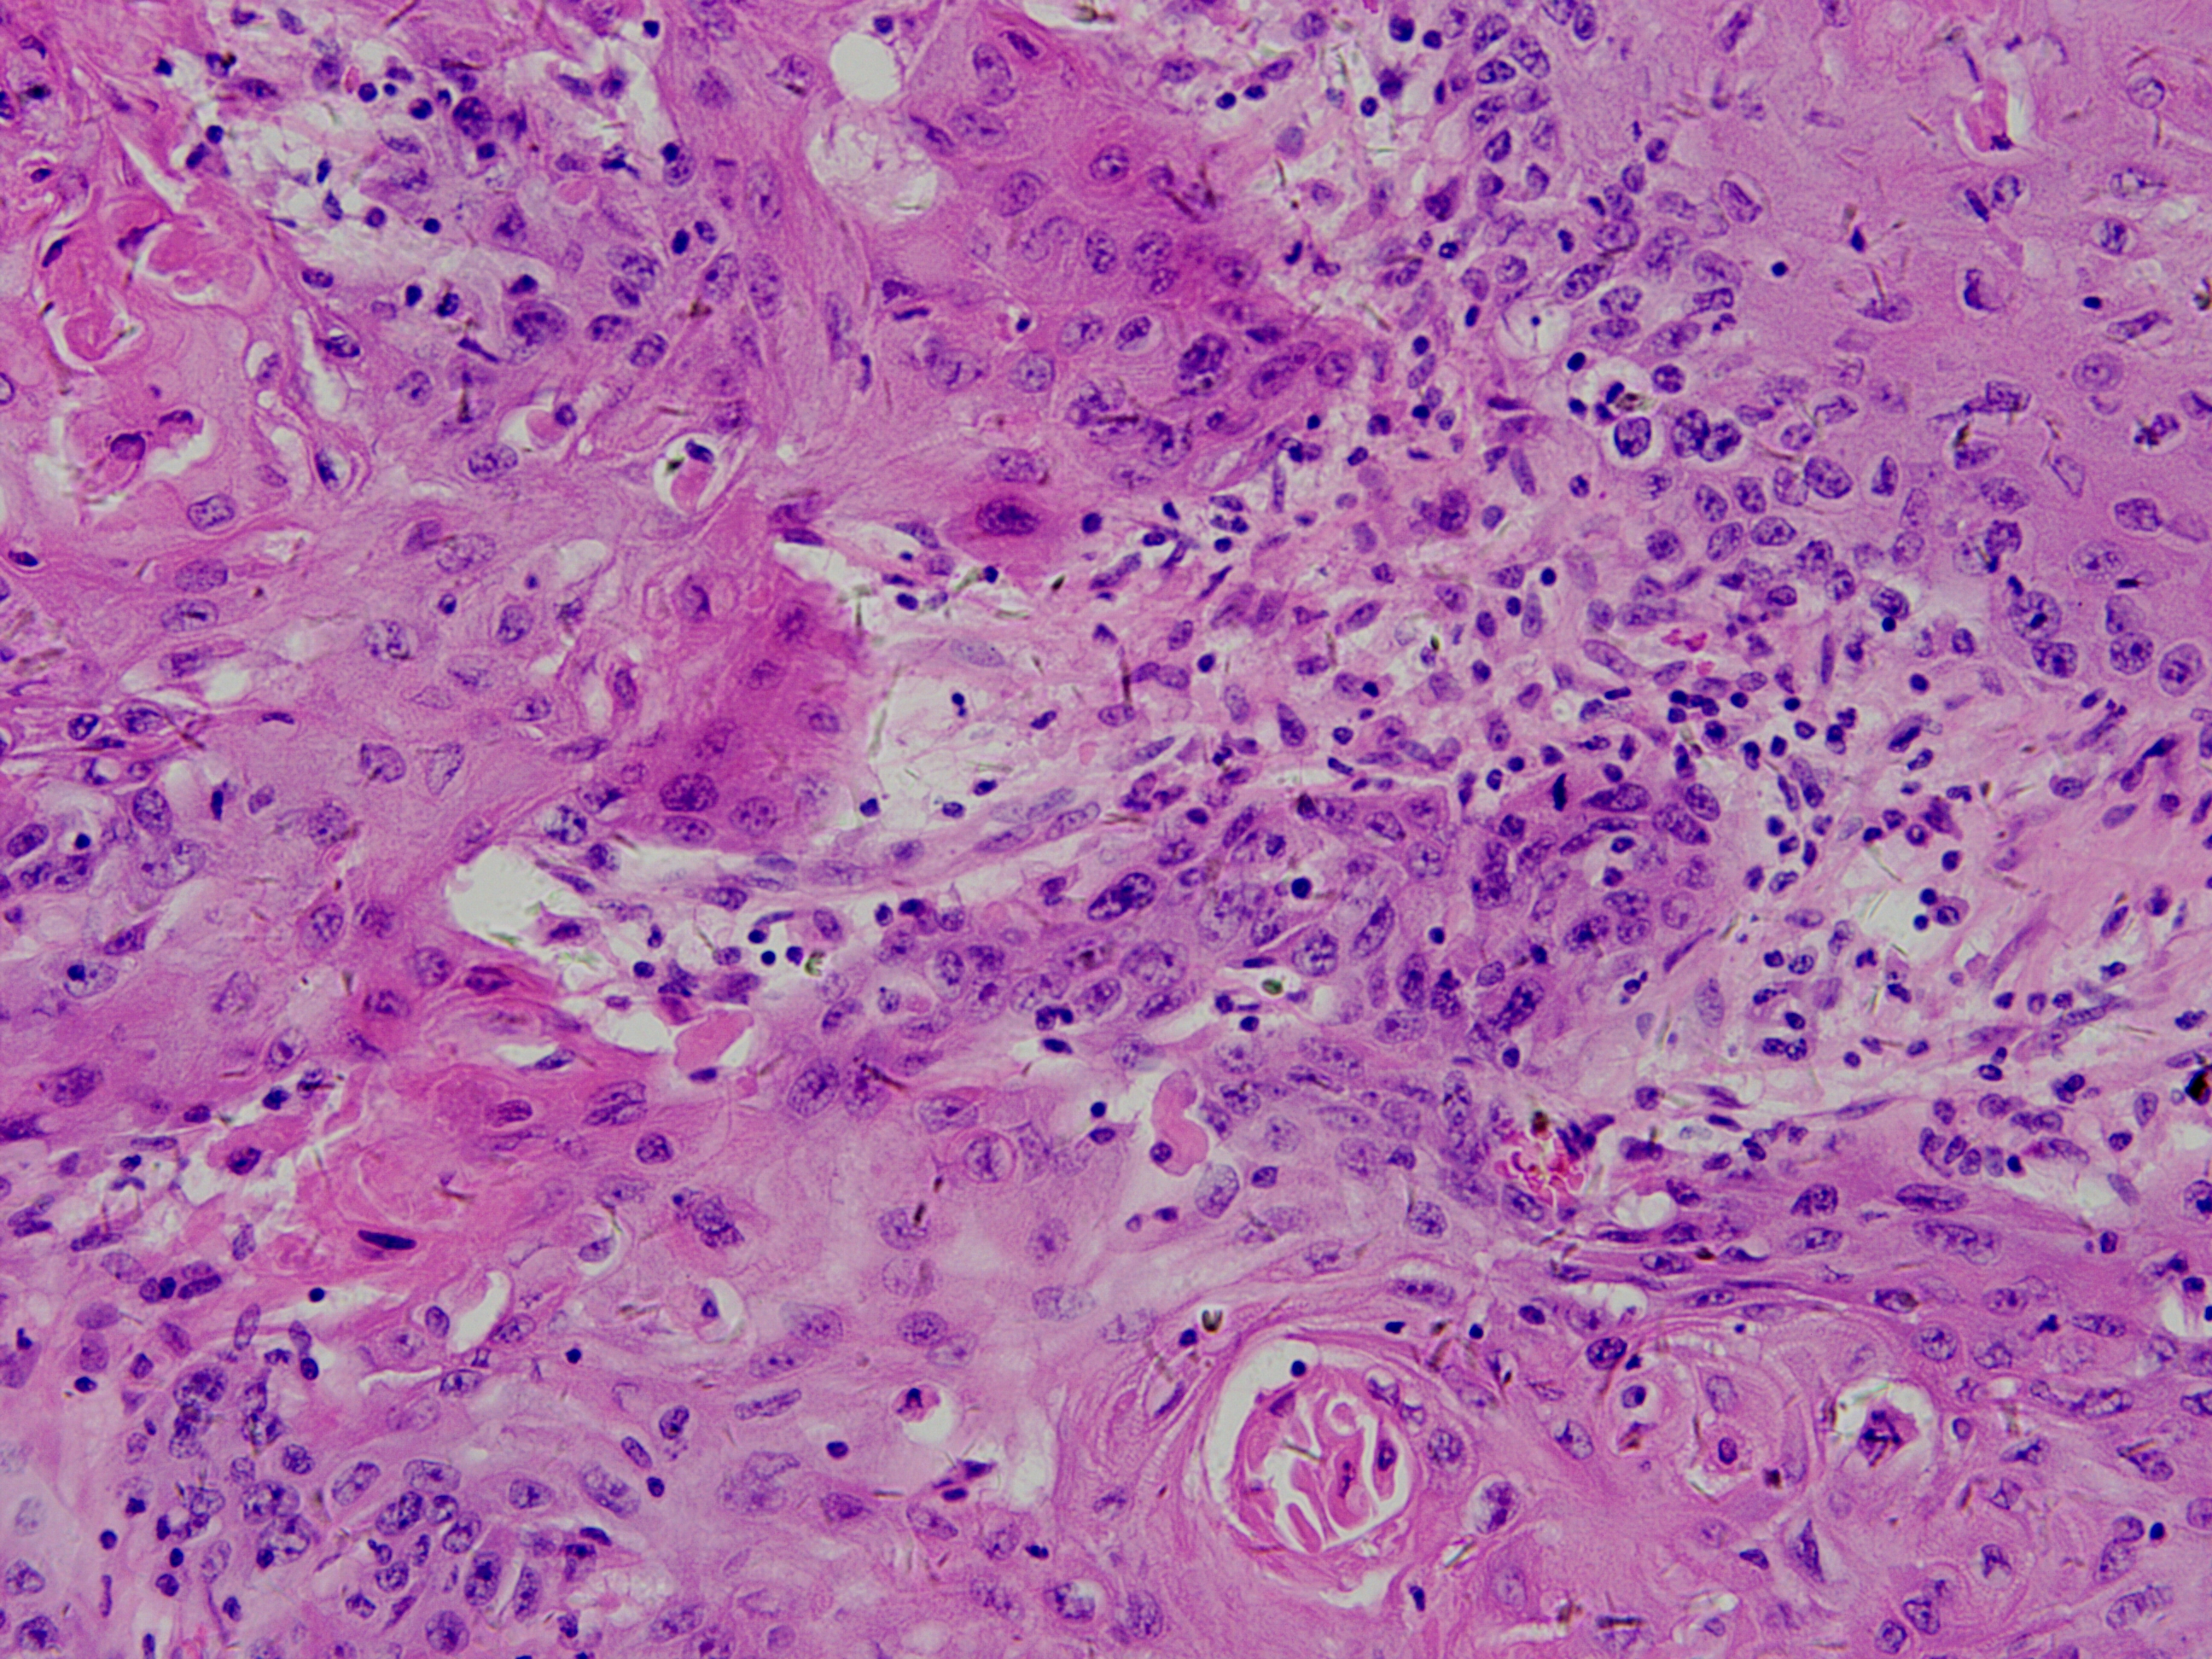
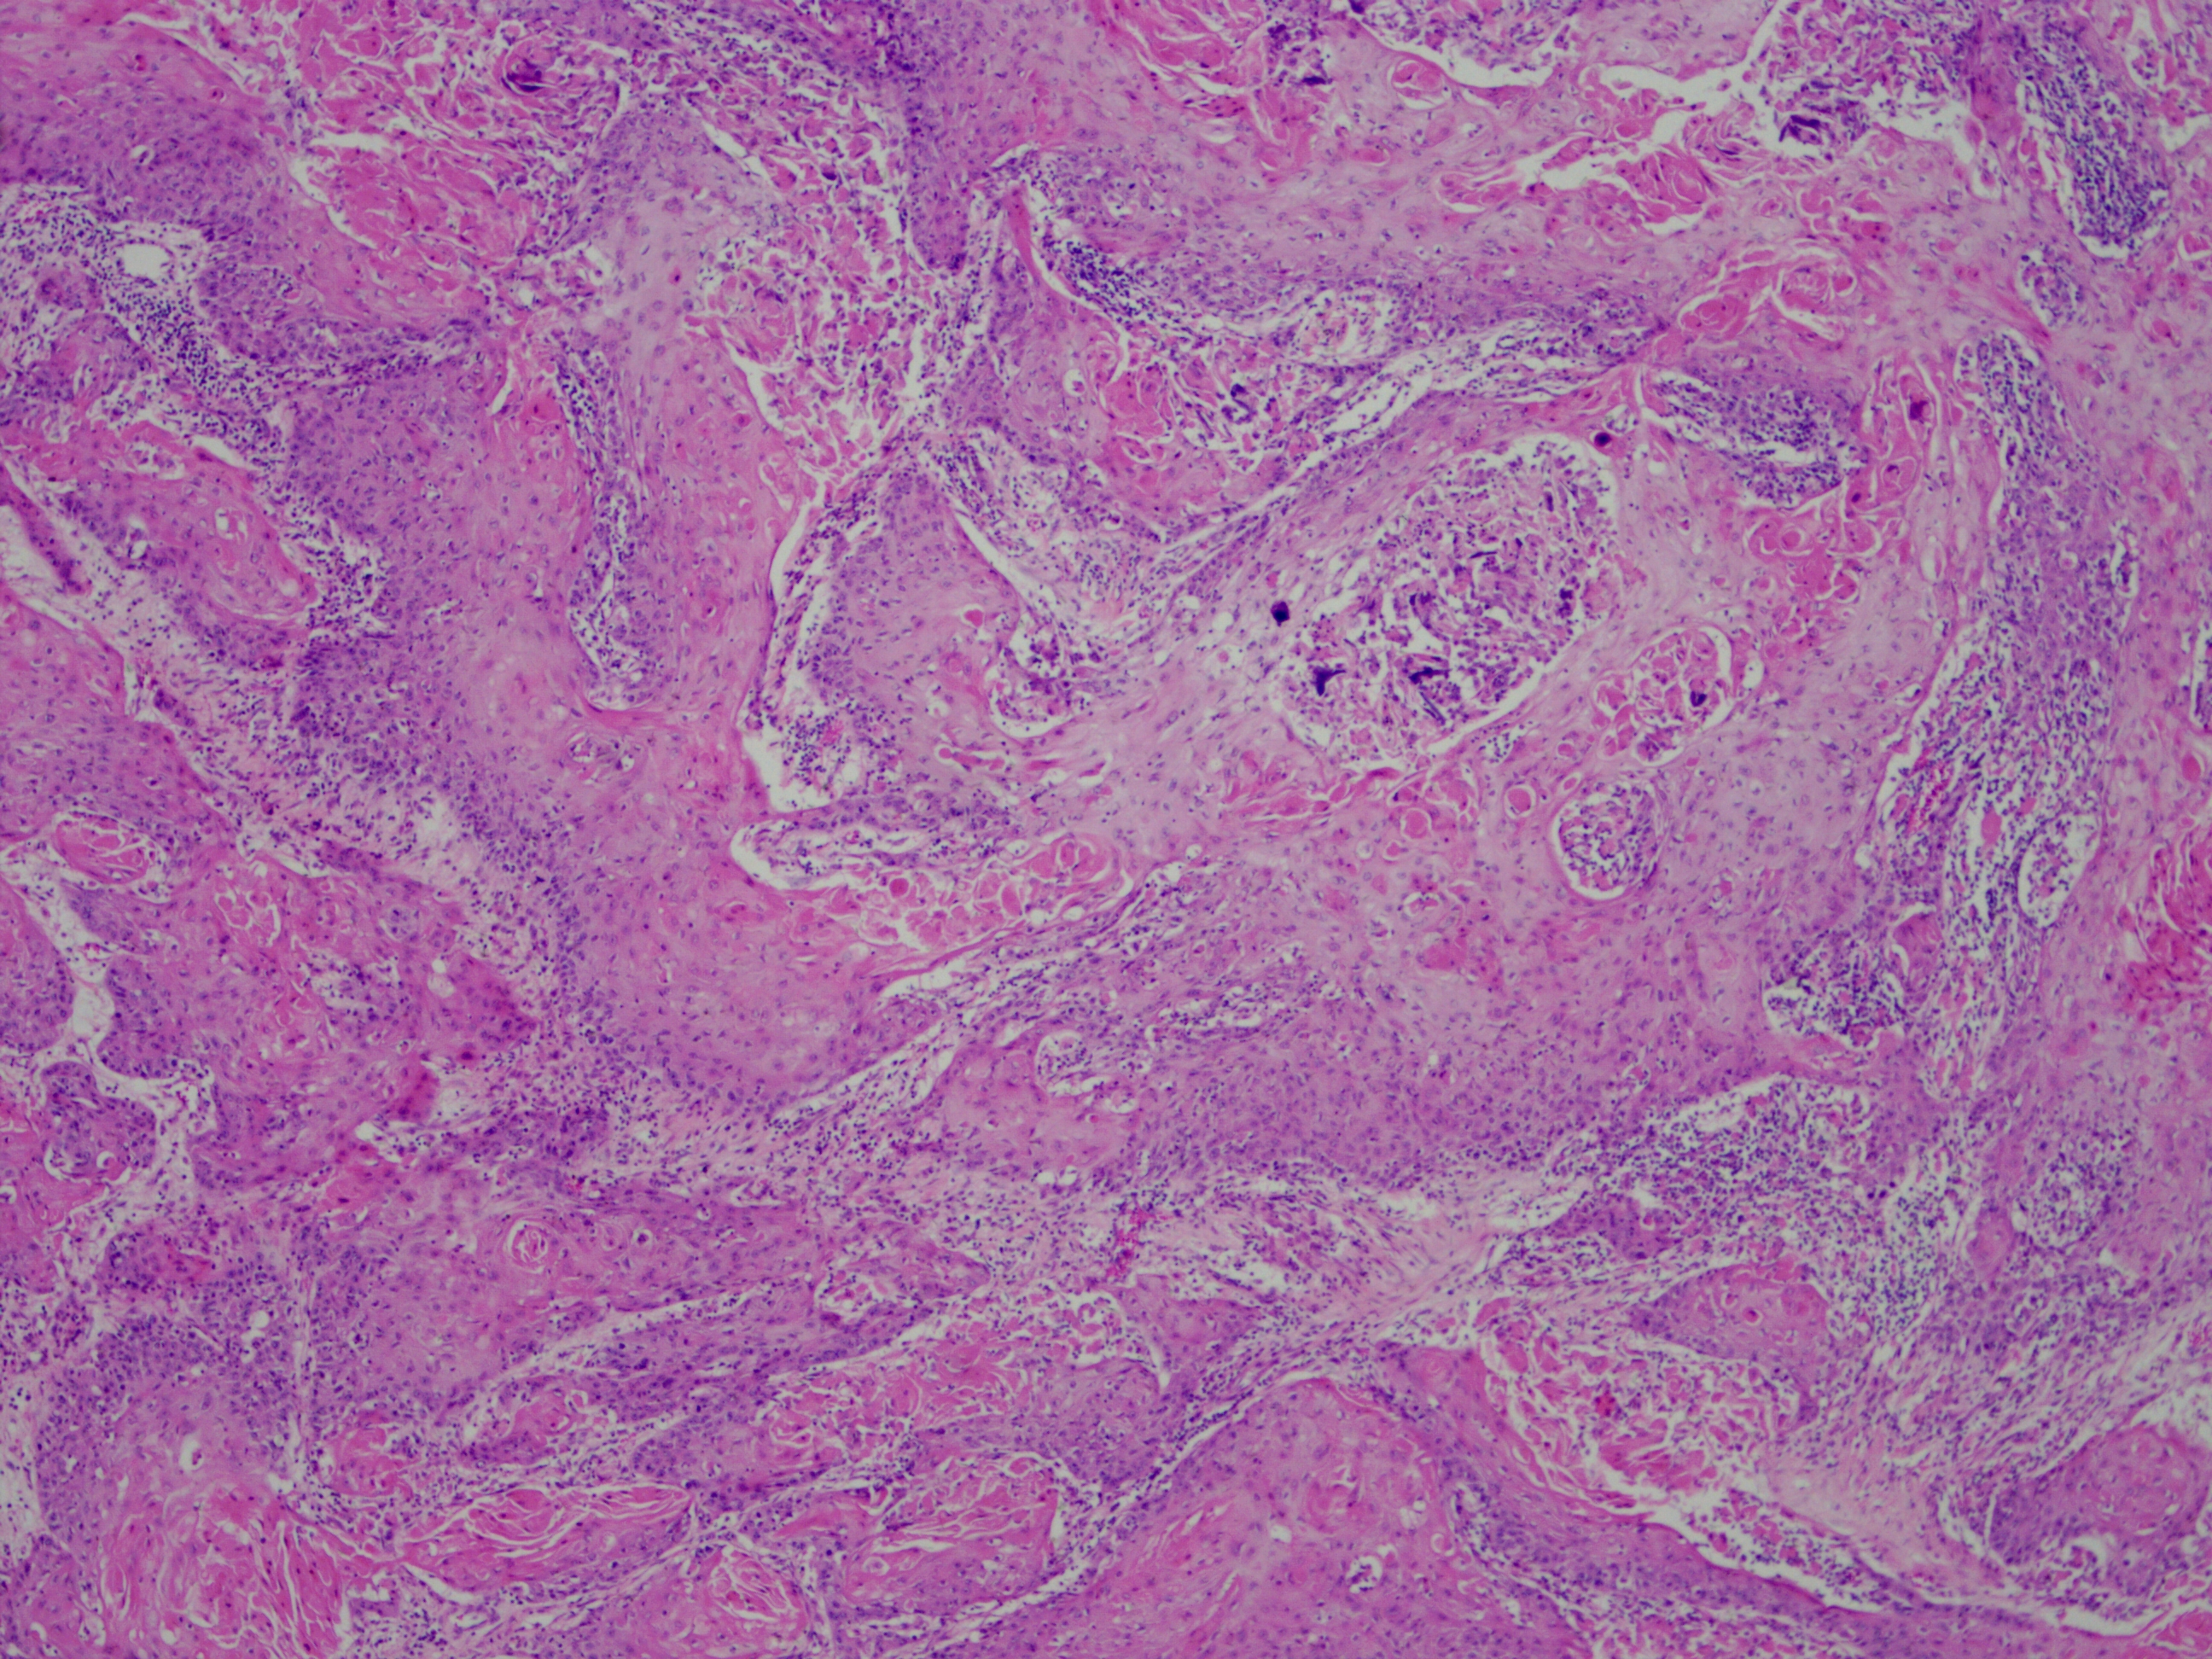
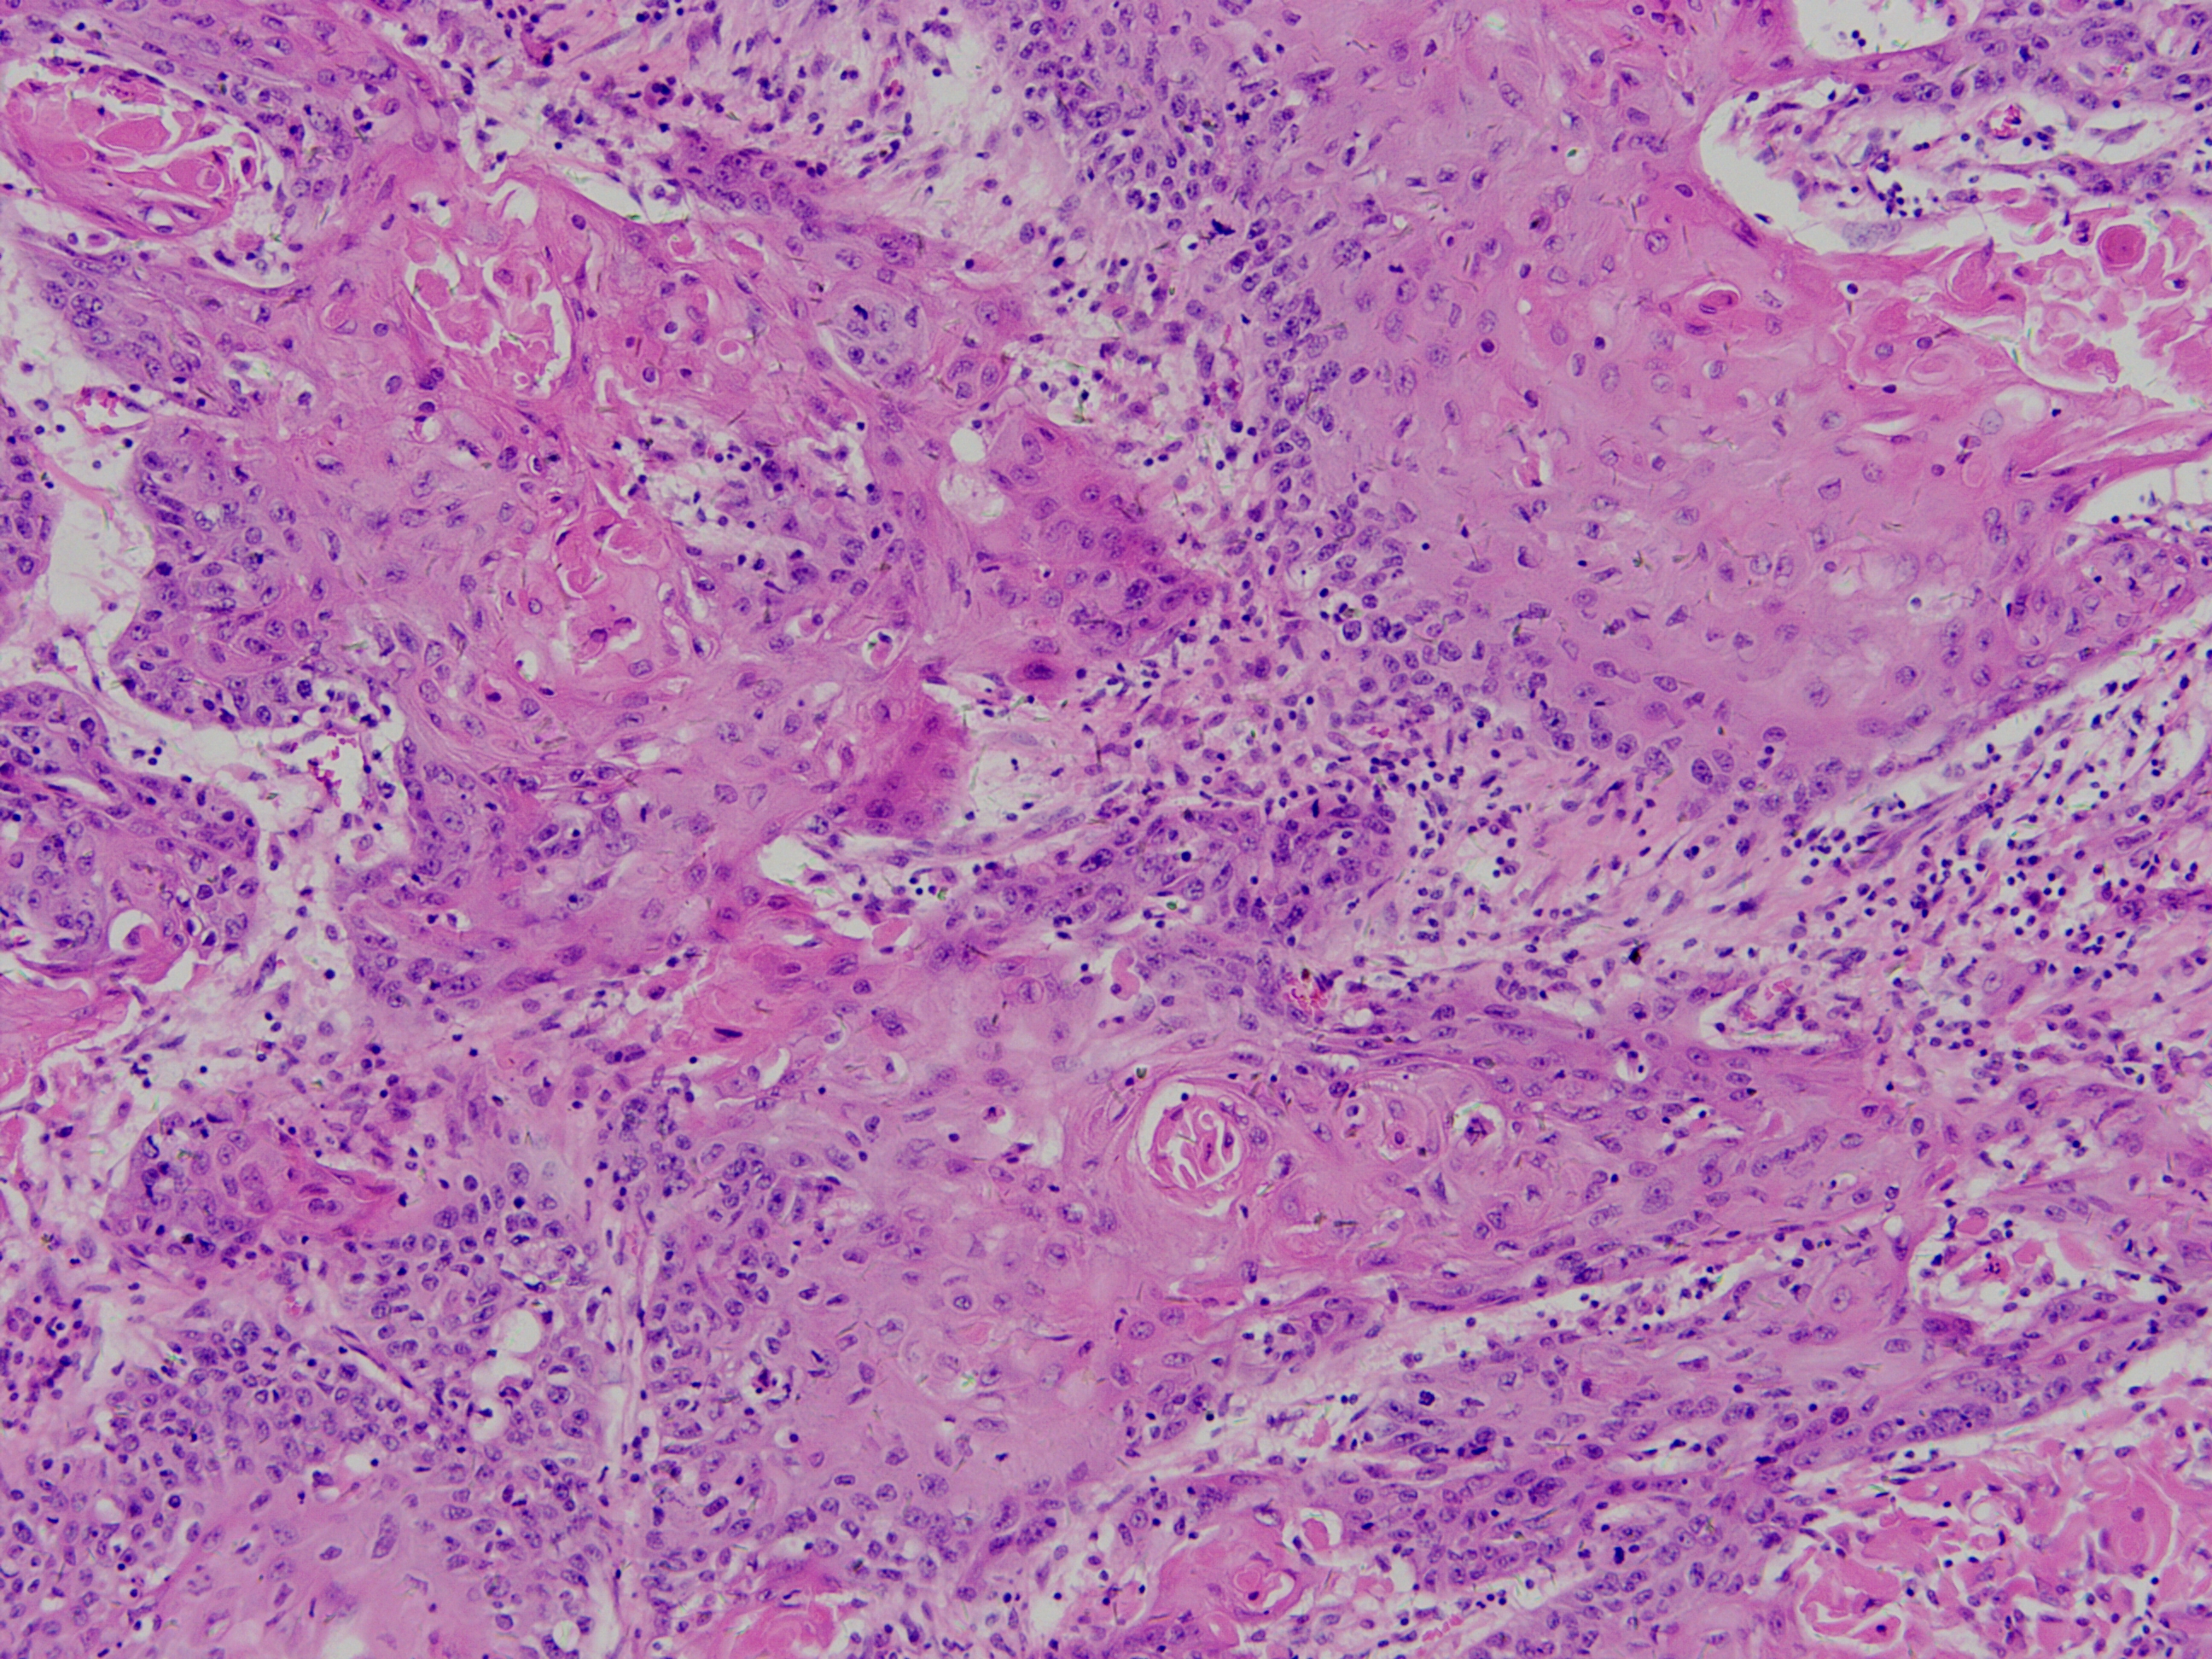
Light microscopy, hematoxylin and eosin stain, tissue from the oropharynx or palate. In view is the core of the tumor using 20x, 4x and 10x objectives, in that order.
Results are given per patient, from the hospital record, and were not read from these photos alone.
The tumor was diagnosed as well differentiated squamous cell carcinoma of the oropharynx or palate. No evidence of perineural invasion, vascular invasion or metastasis to head and neck lymph nodes is recorded. The record gives the surgical margin as clear of tumor.